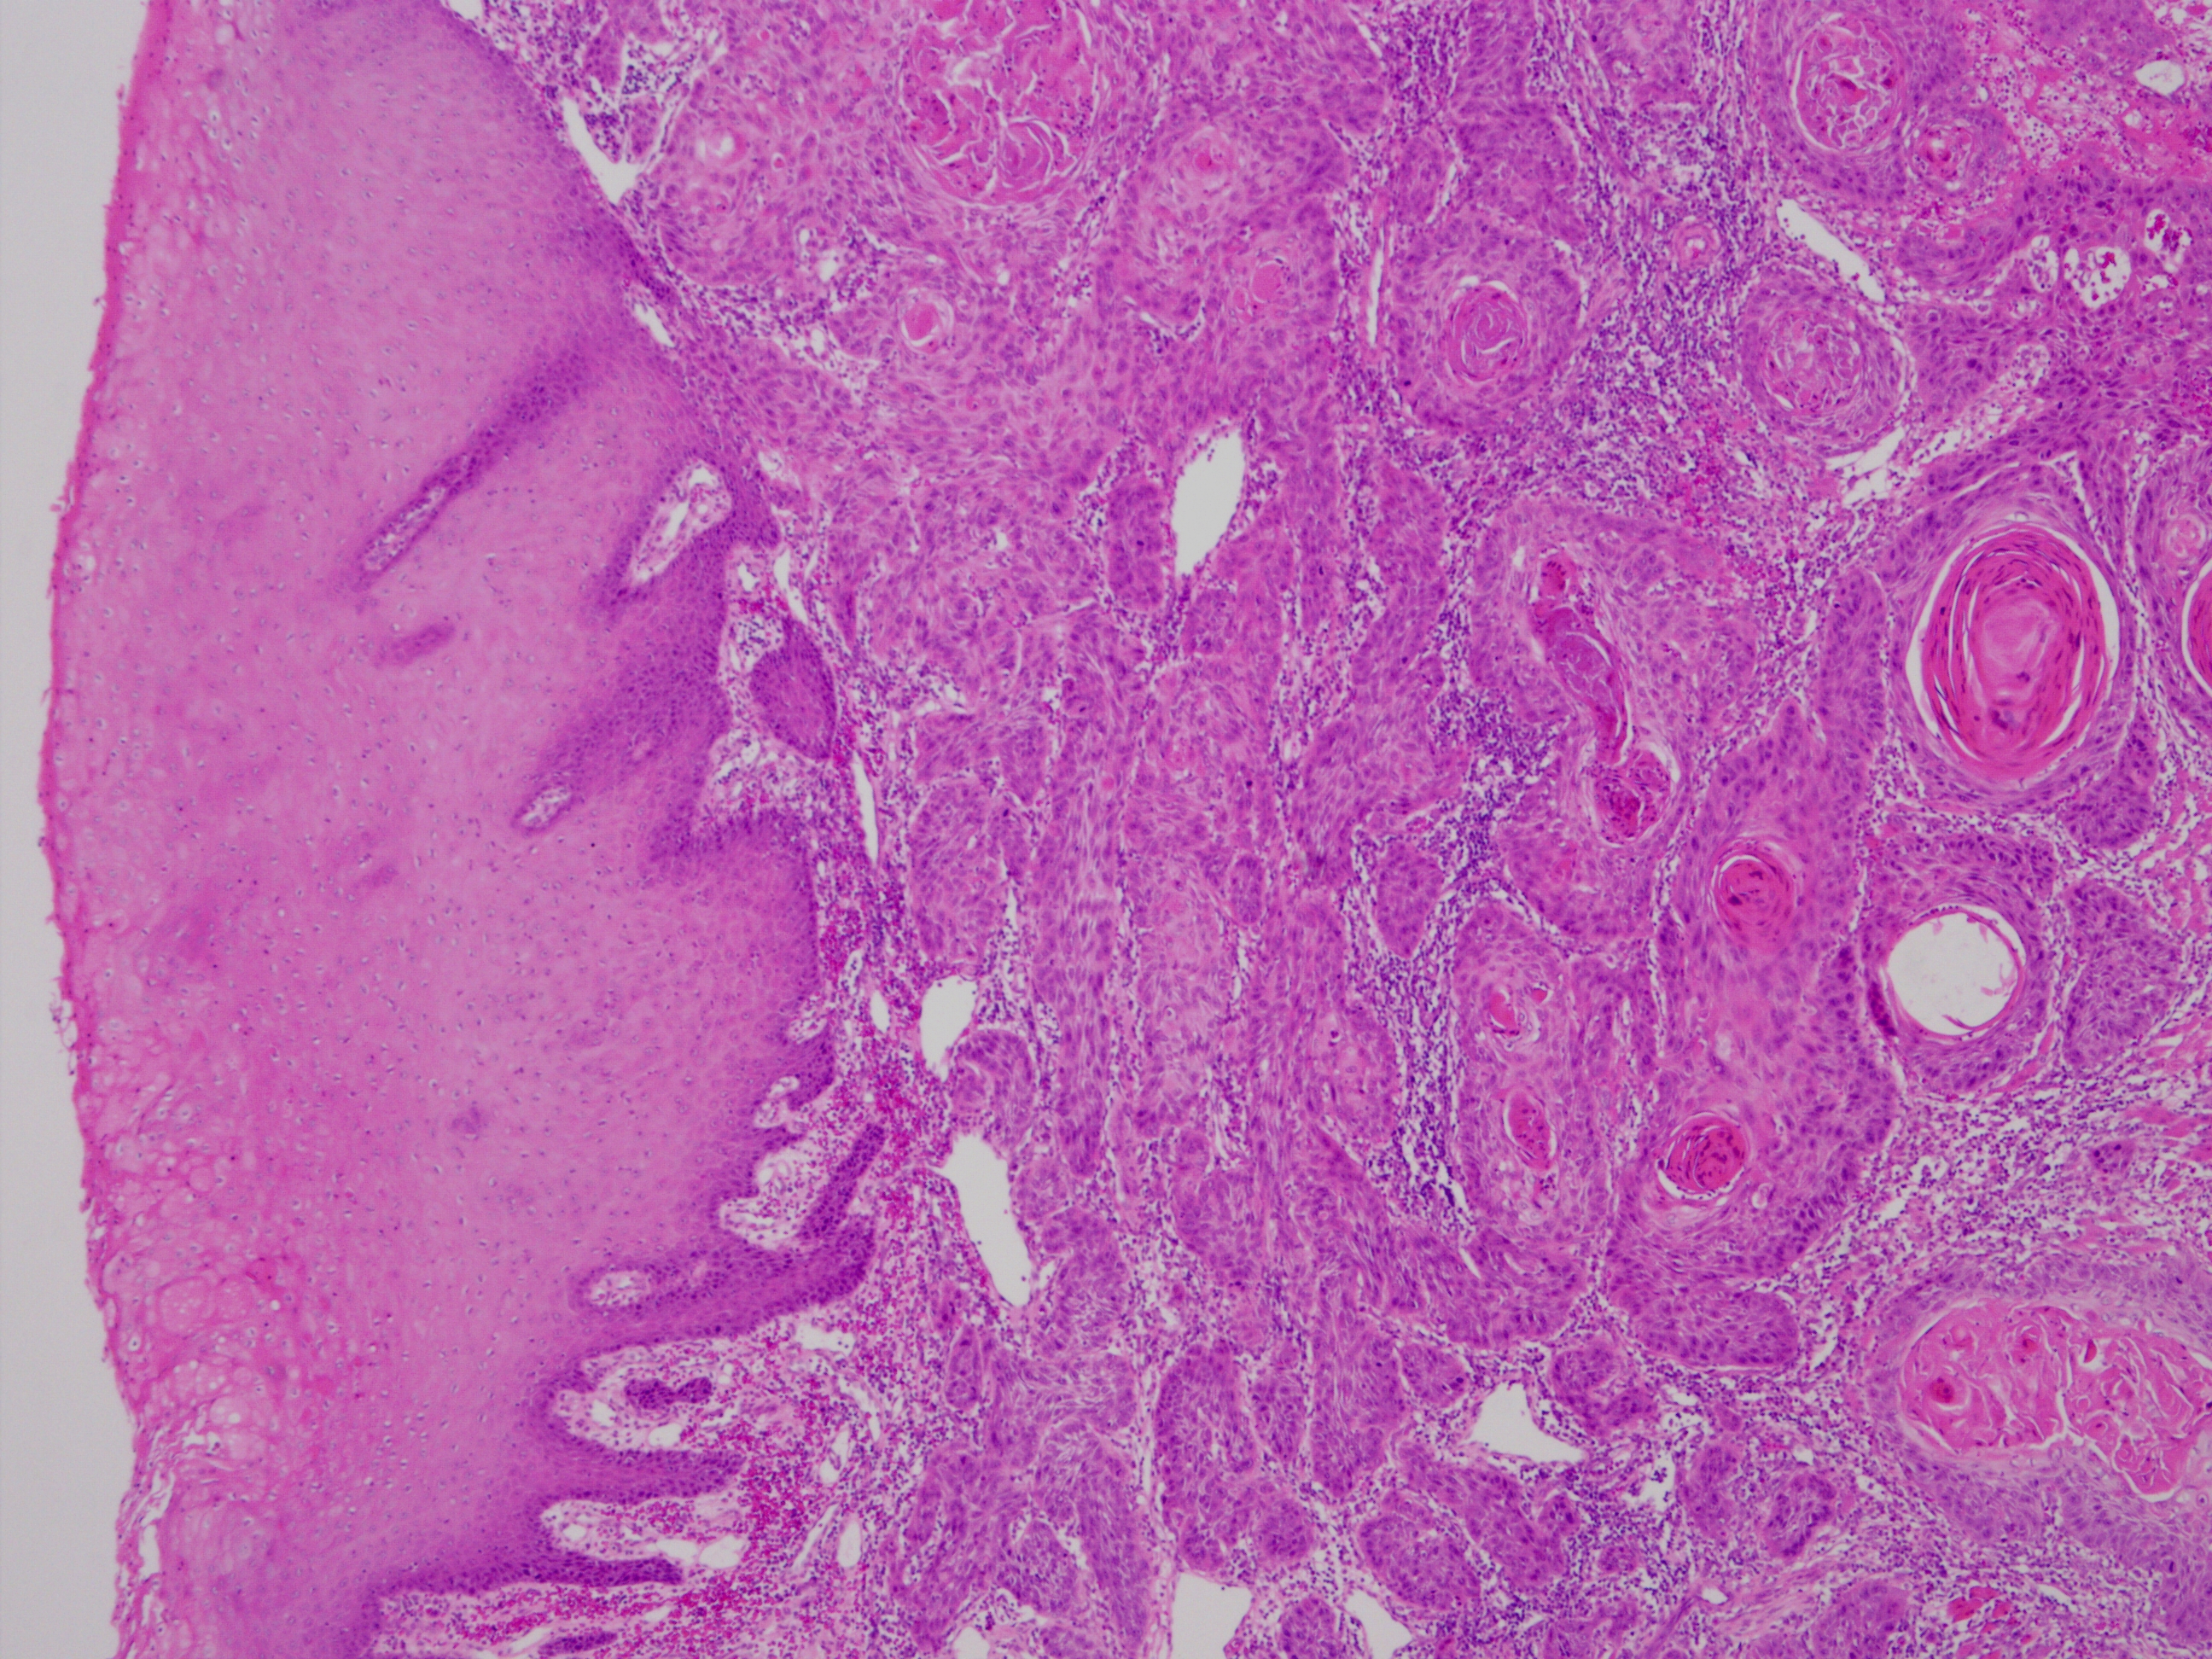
Figure 1. H&E, original magnification x40.
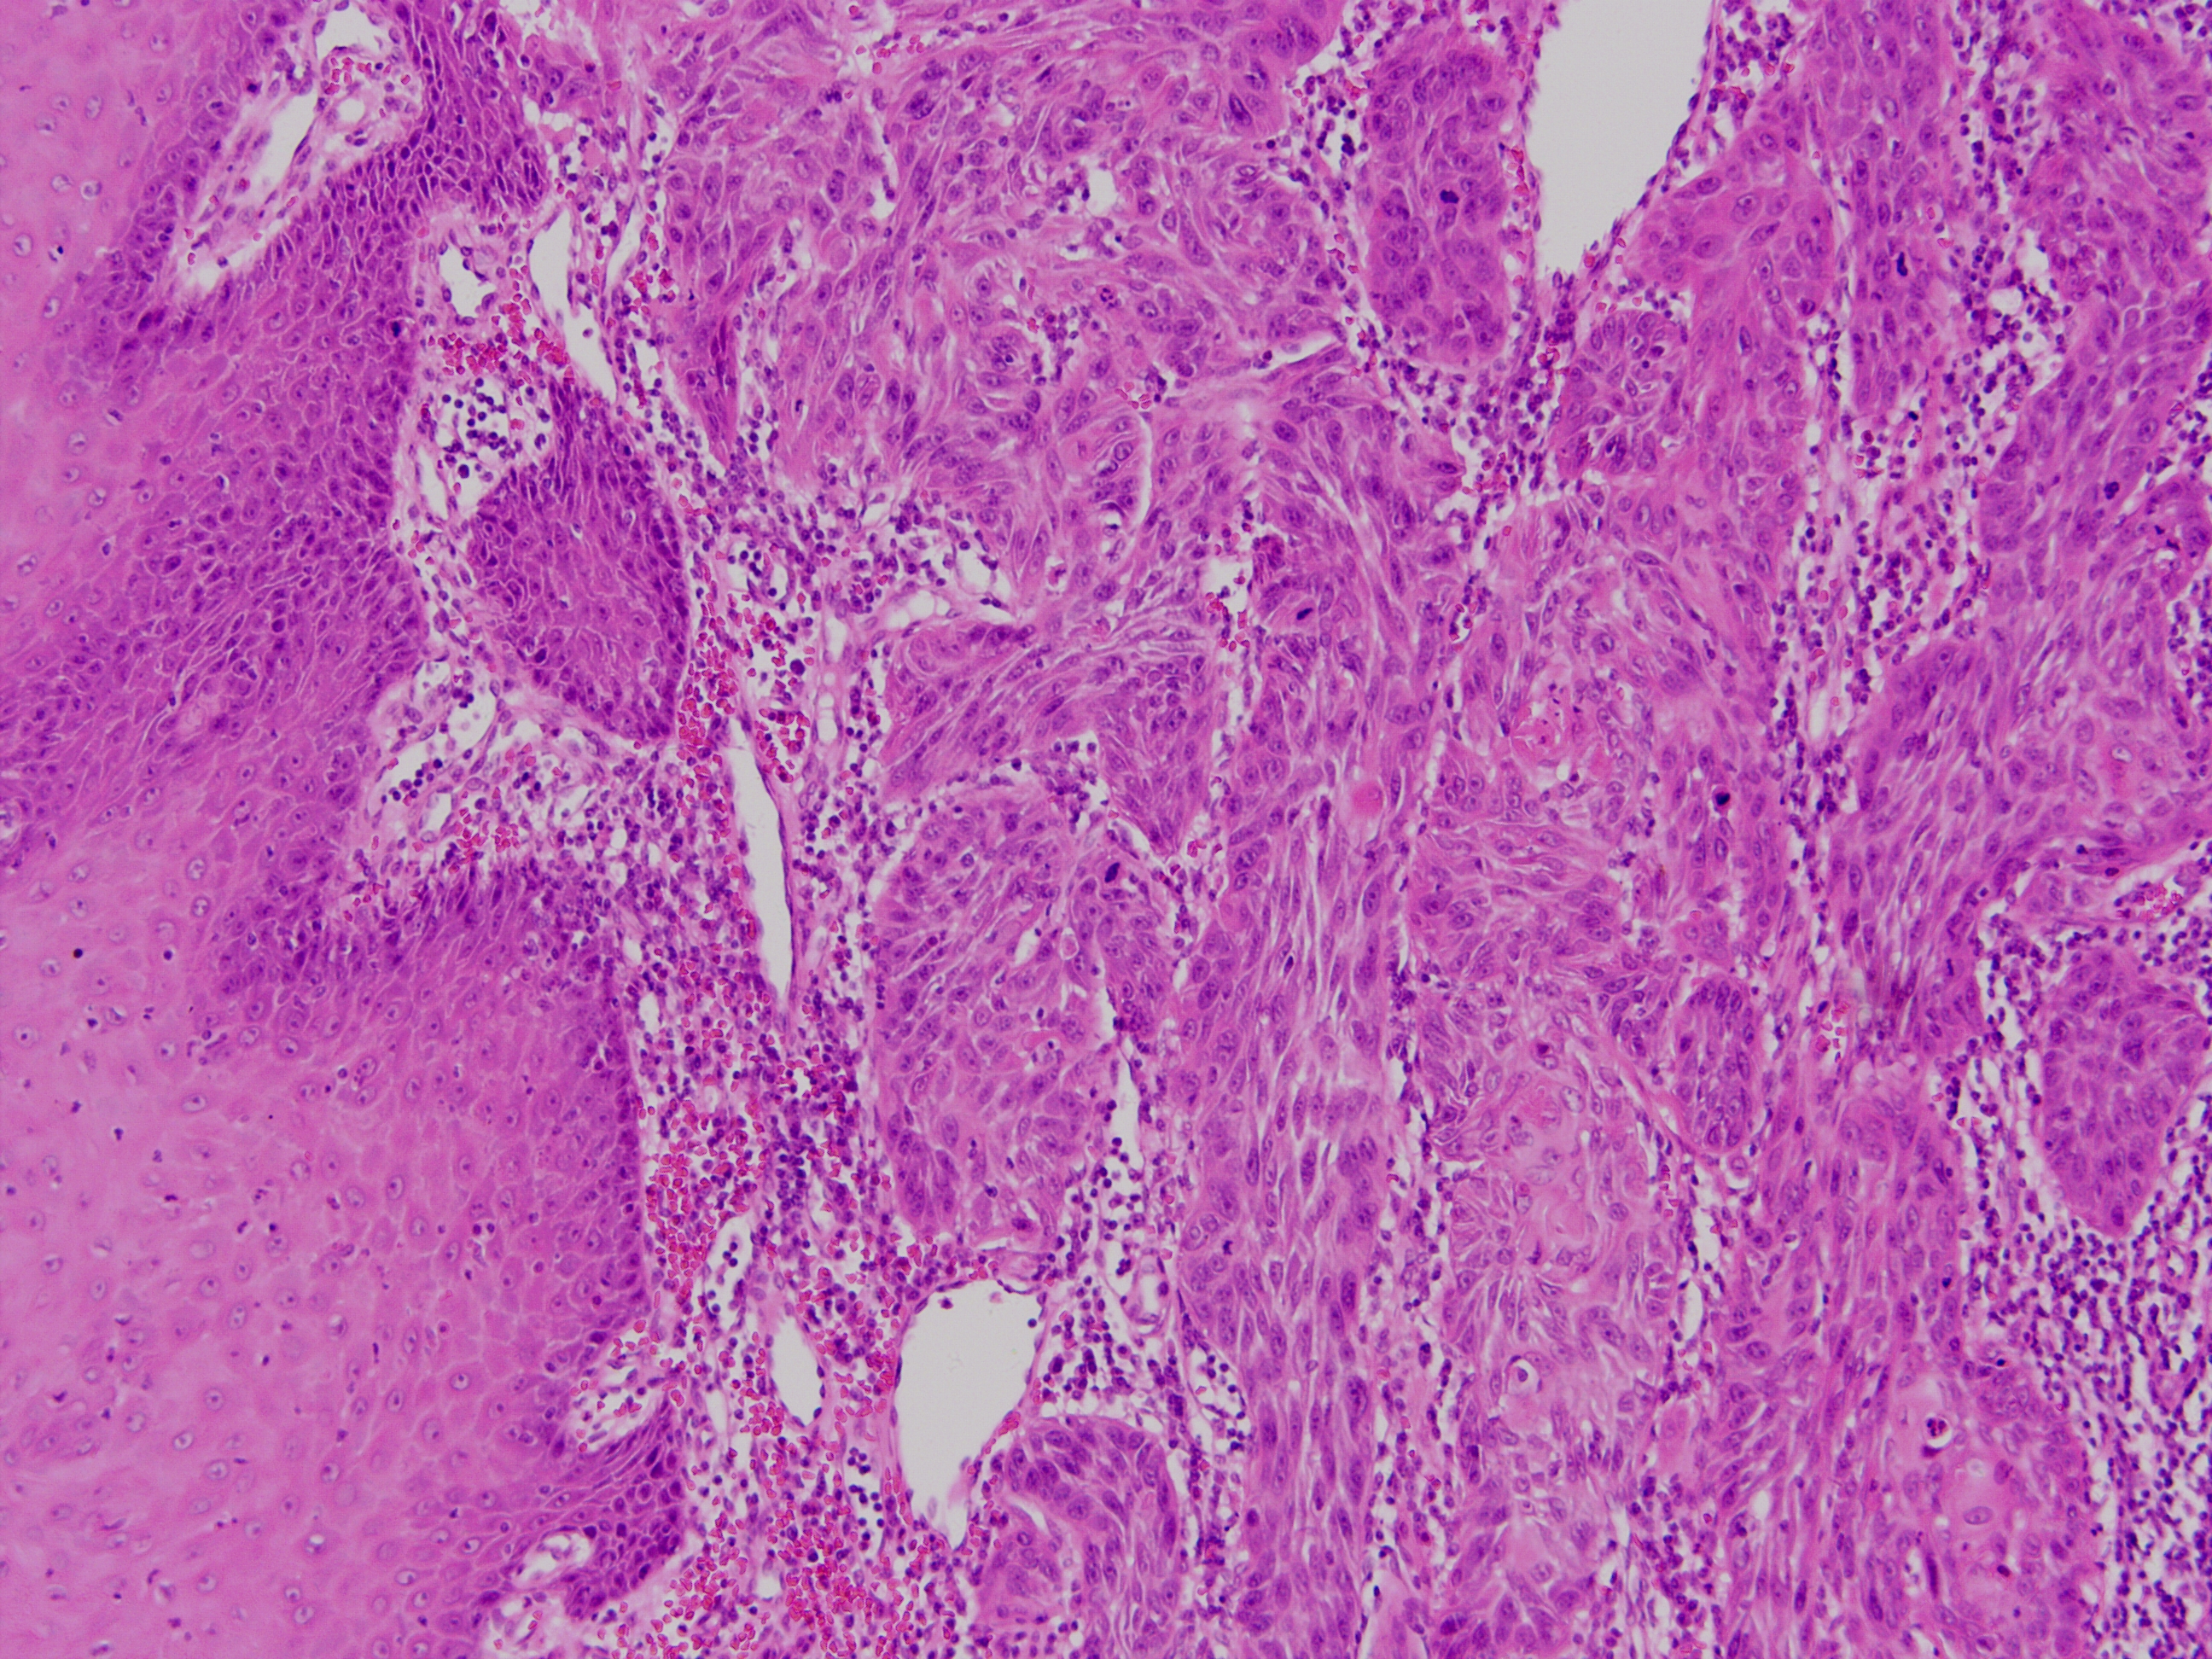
Figure 2. H&E, original magnification x100.
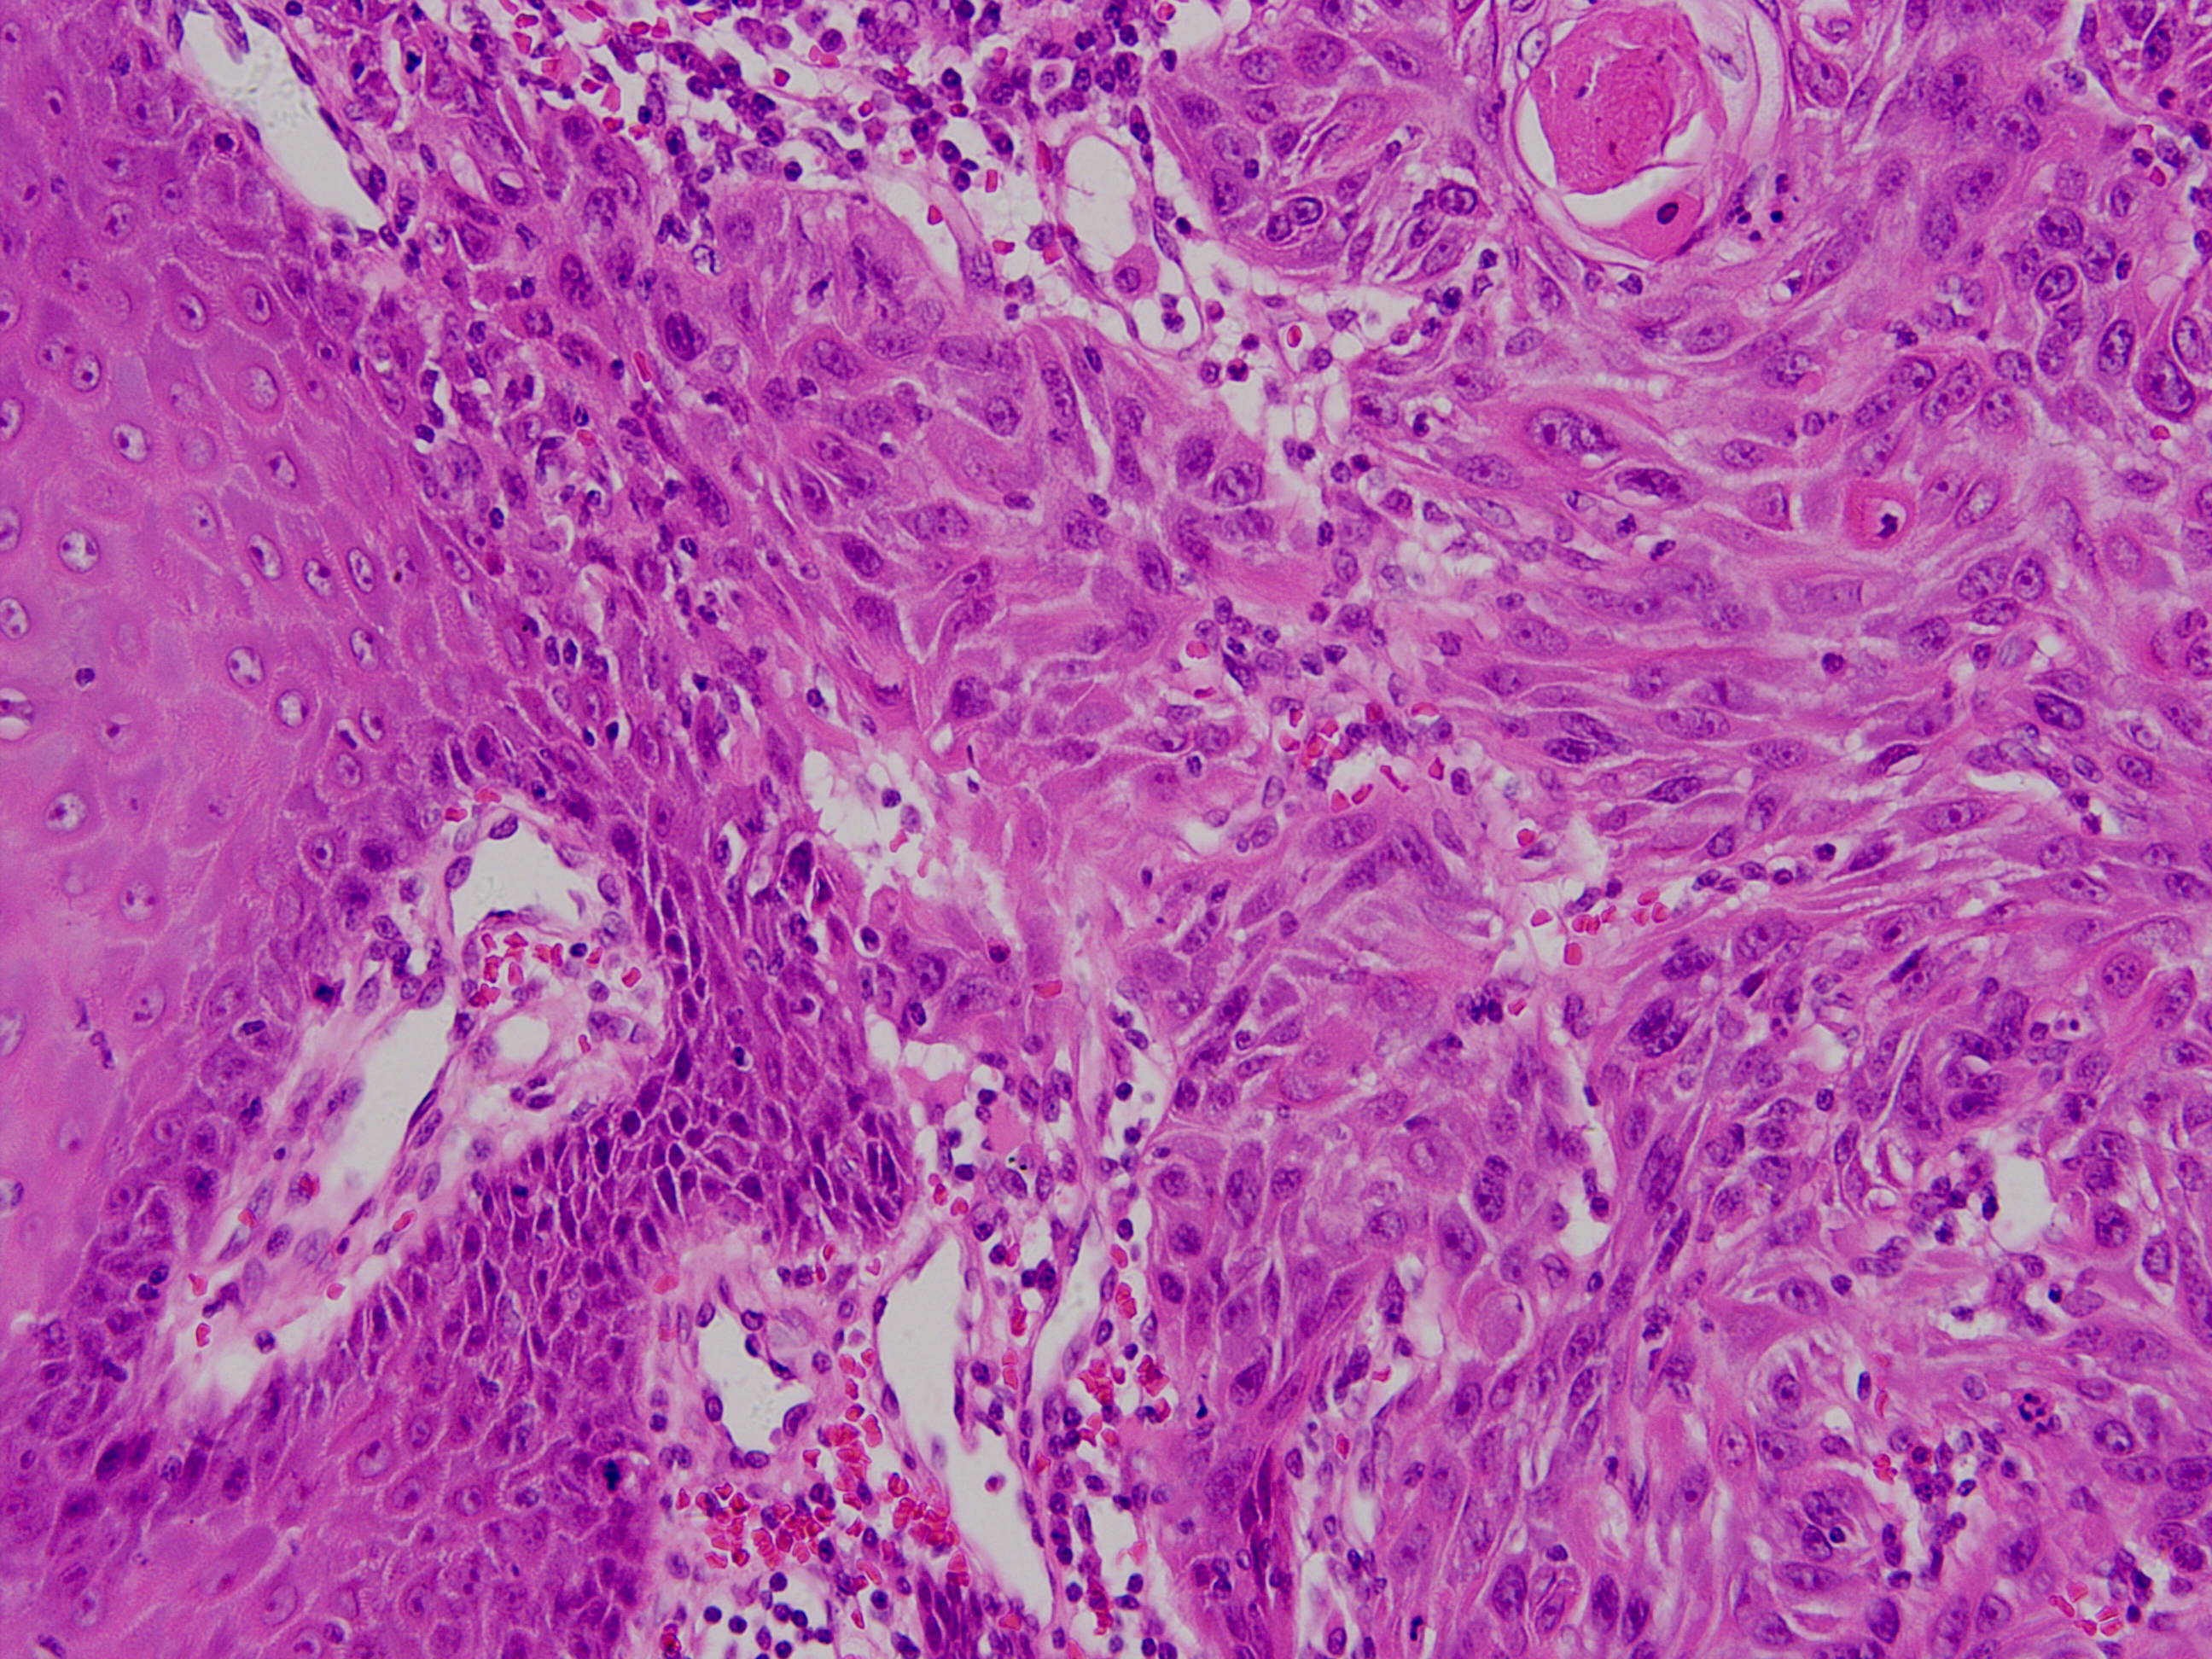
Figure 3. H&E, original magnification x200.
Light microscopy, hematoxylin and eosin stain, tissue from the tongue. In view is the tumor.
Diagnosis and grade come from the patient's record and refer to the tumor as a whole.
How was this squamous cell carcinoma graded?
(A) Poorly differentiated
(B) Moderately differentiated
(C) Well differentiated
Answer: (B) Moderately differentiated.